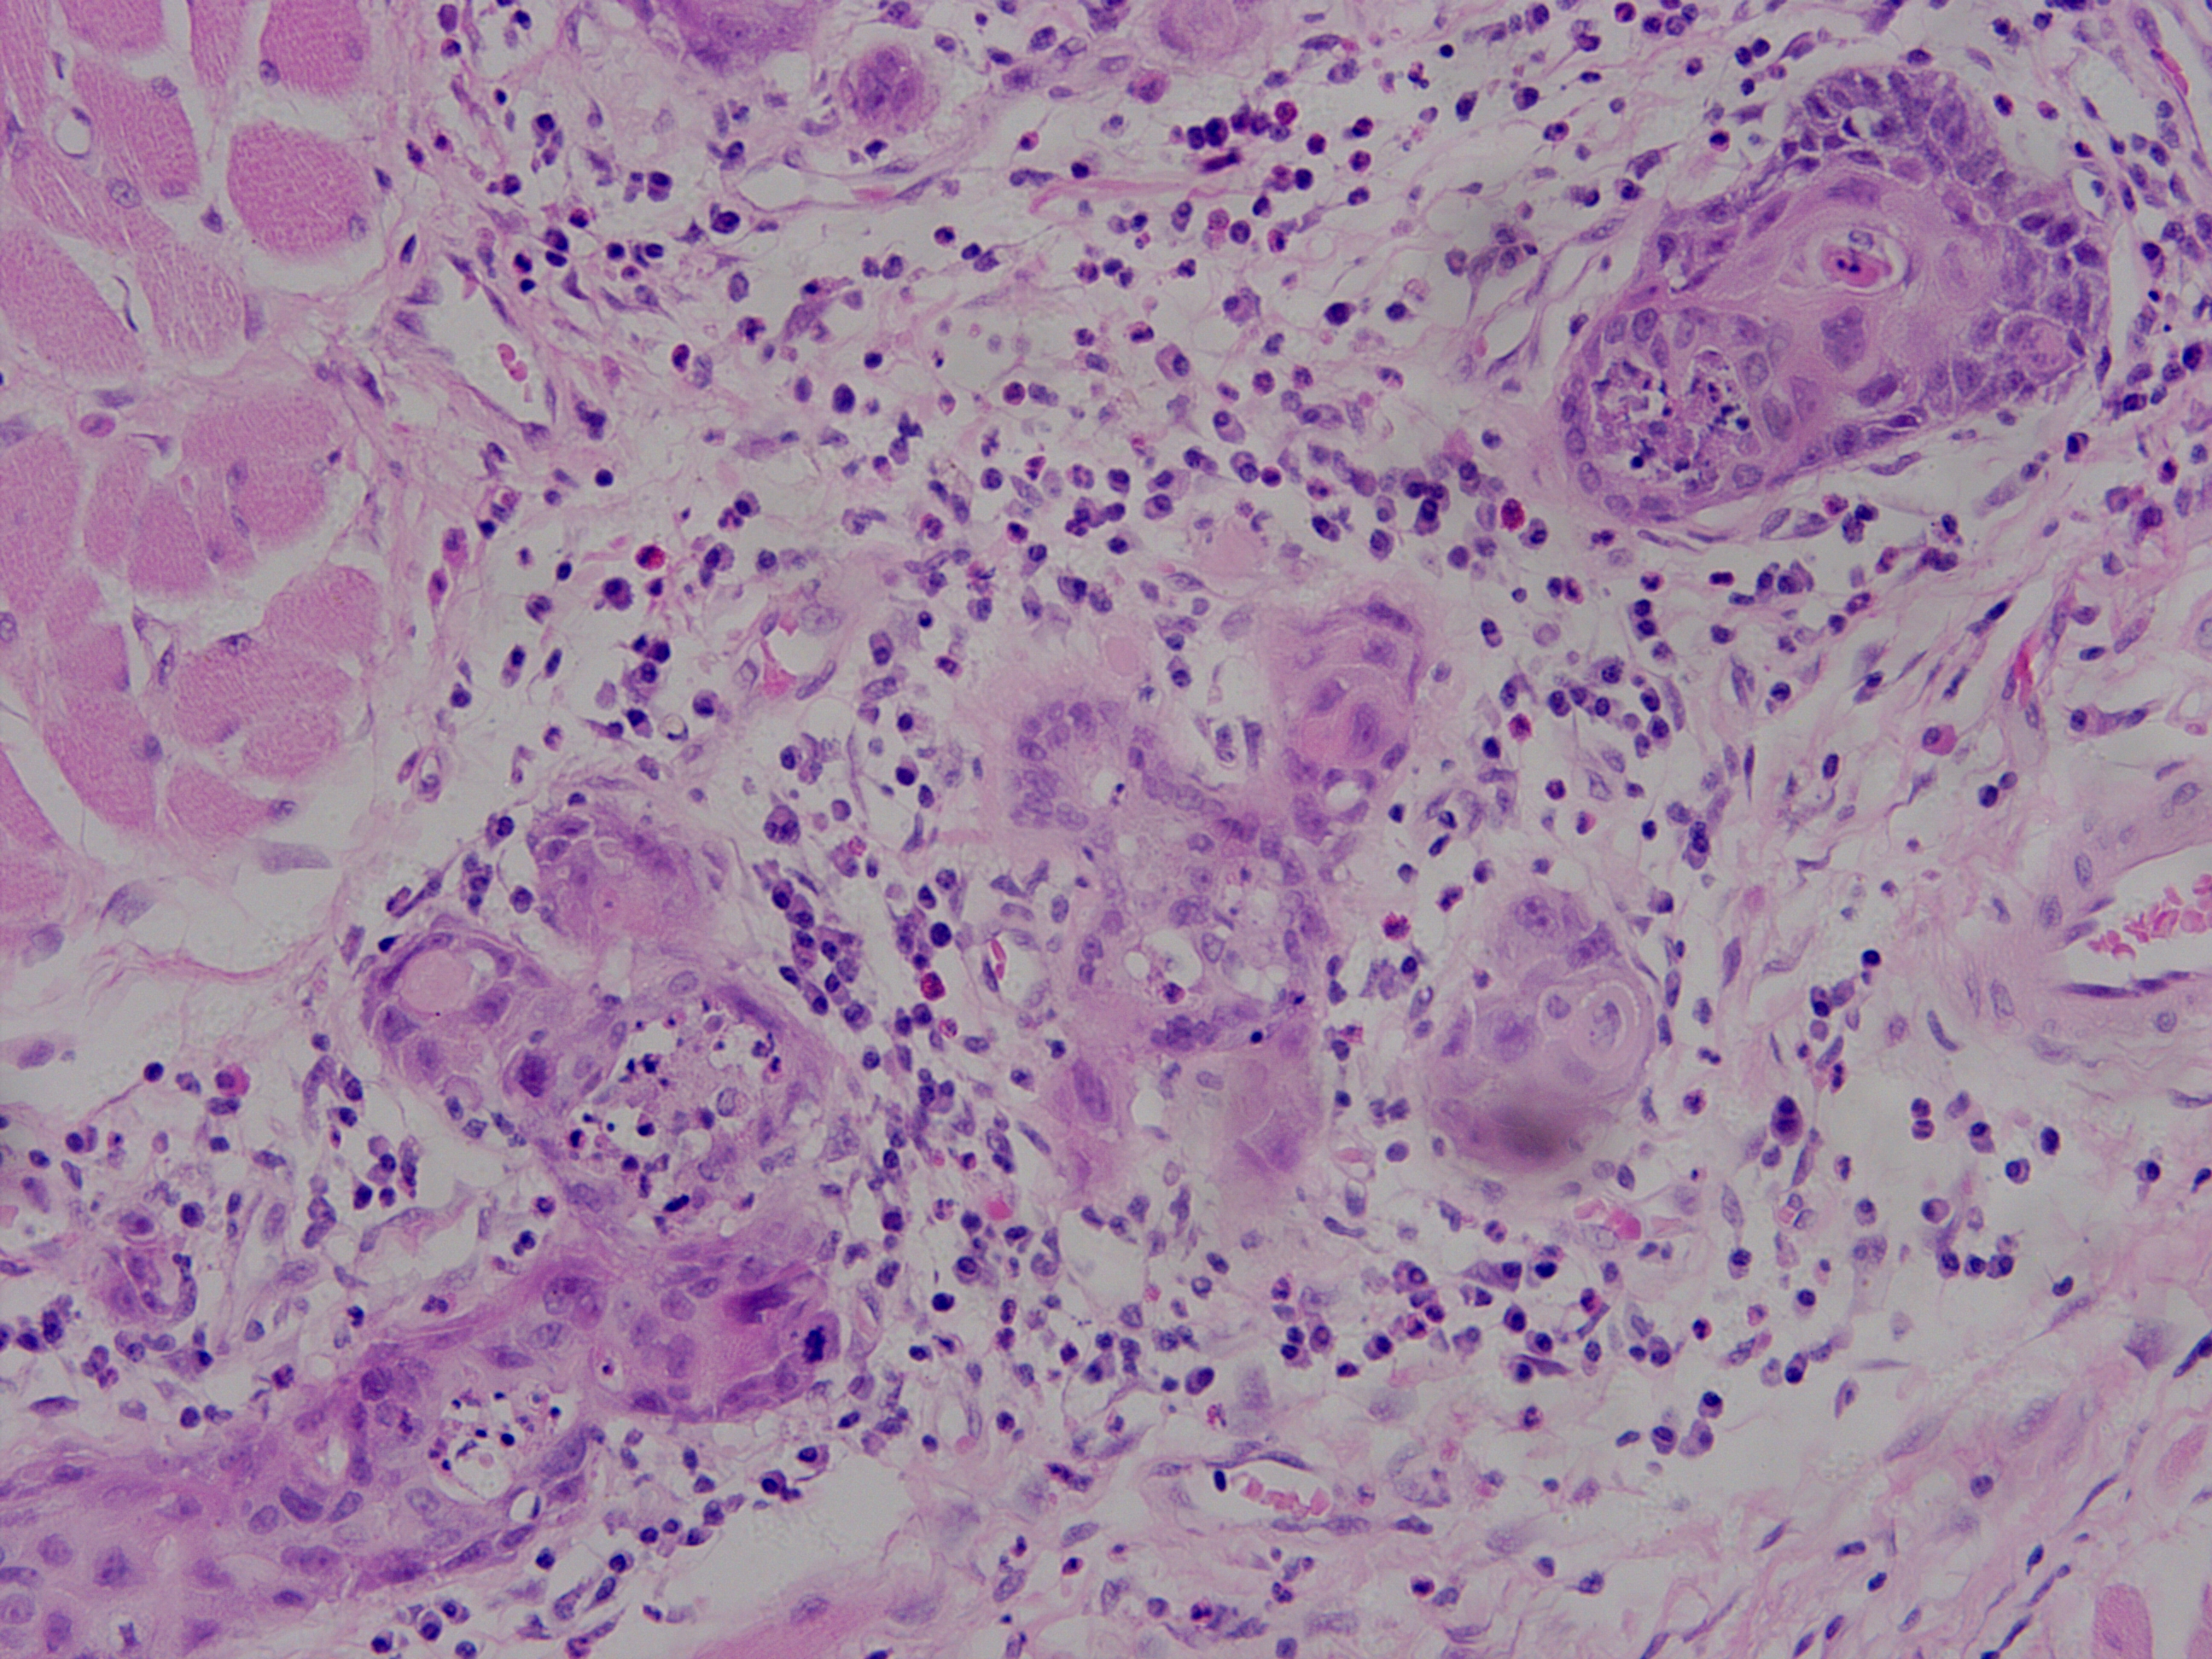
Image 1: H&E stain, original magnification ×200.
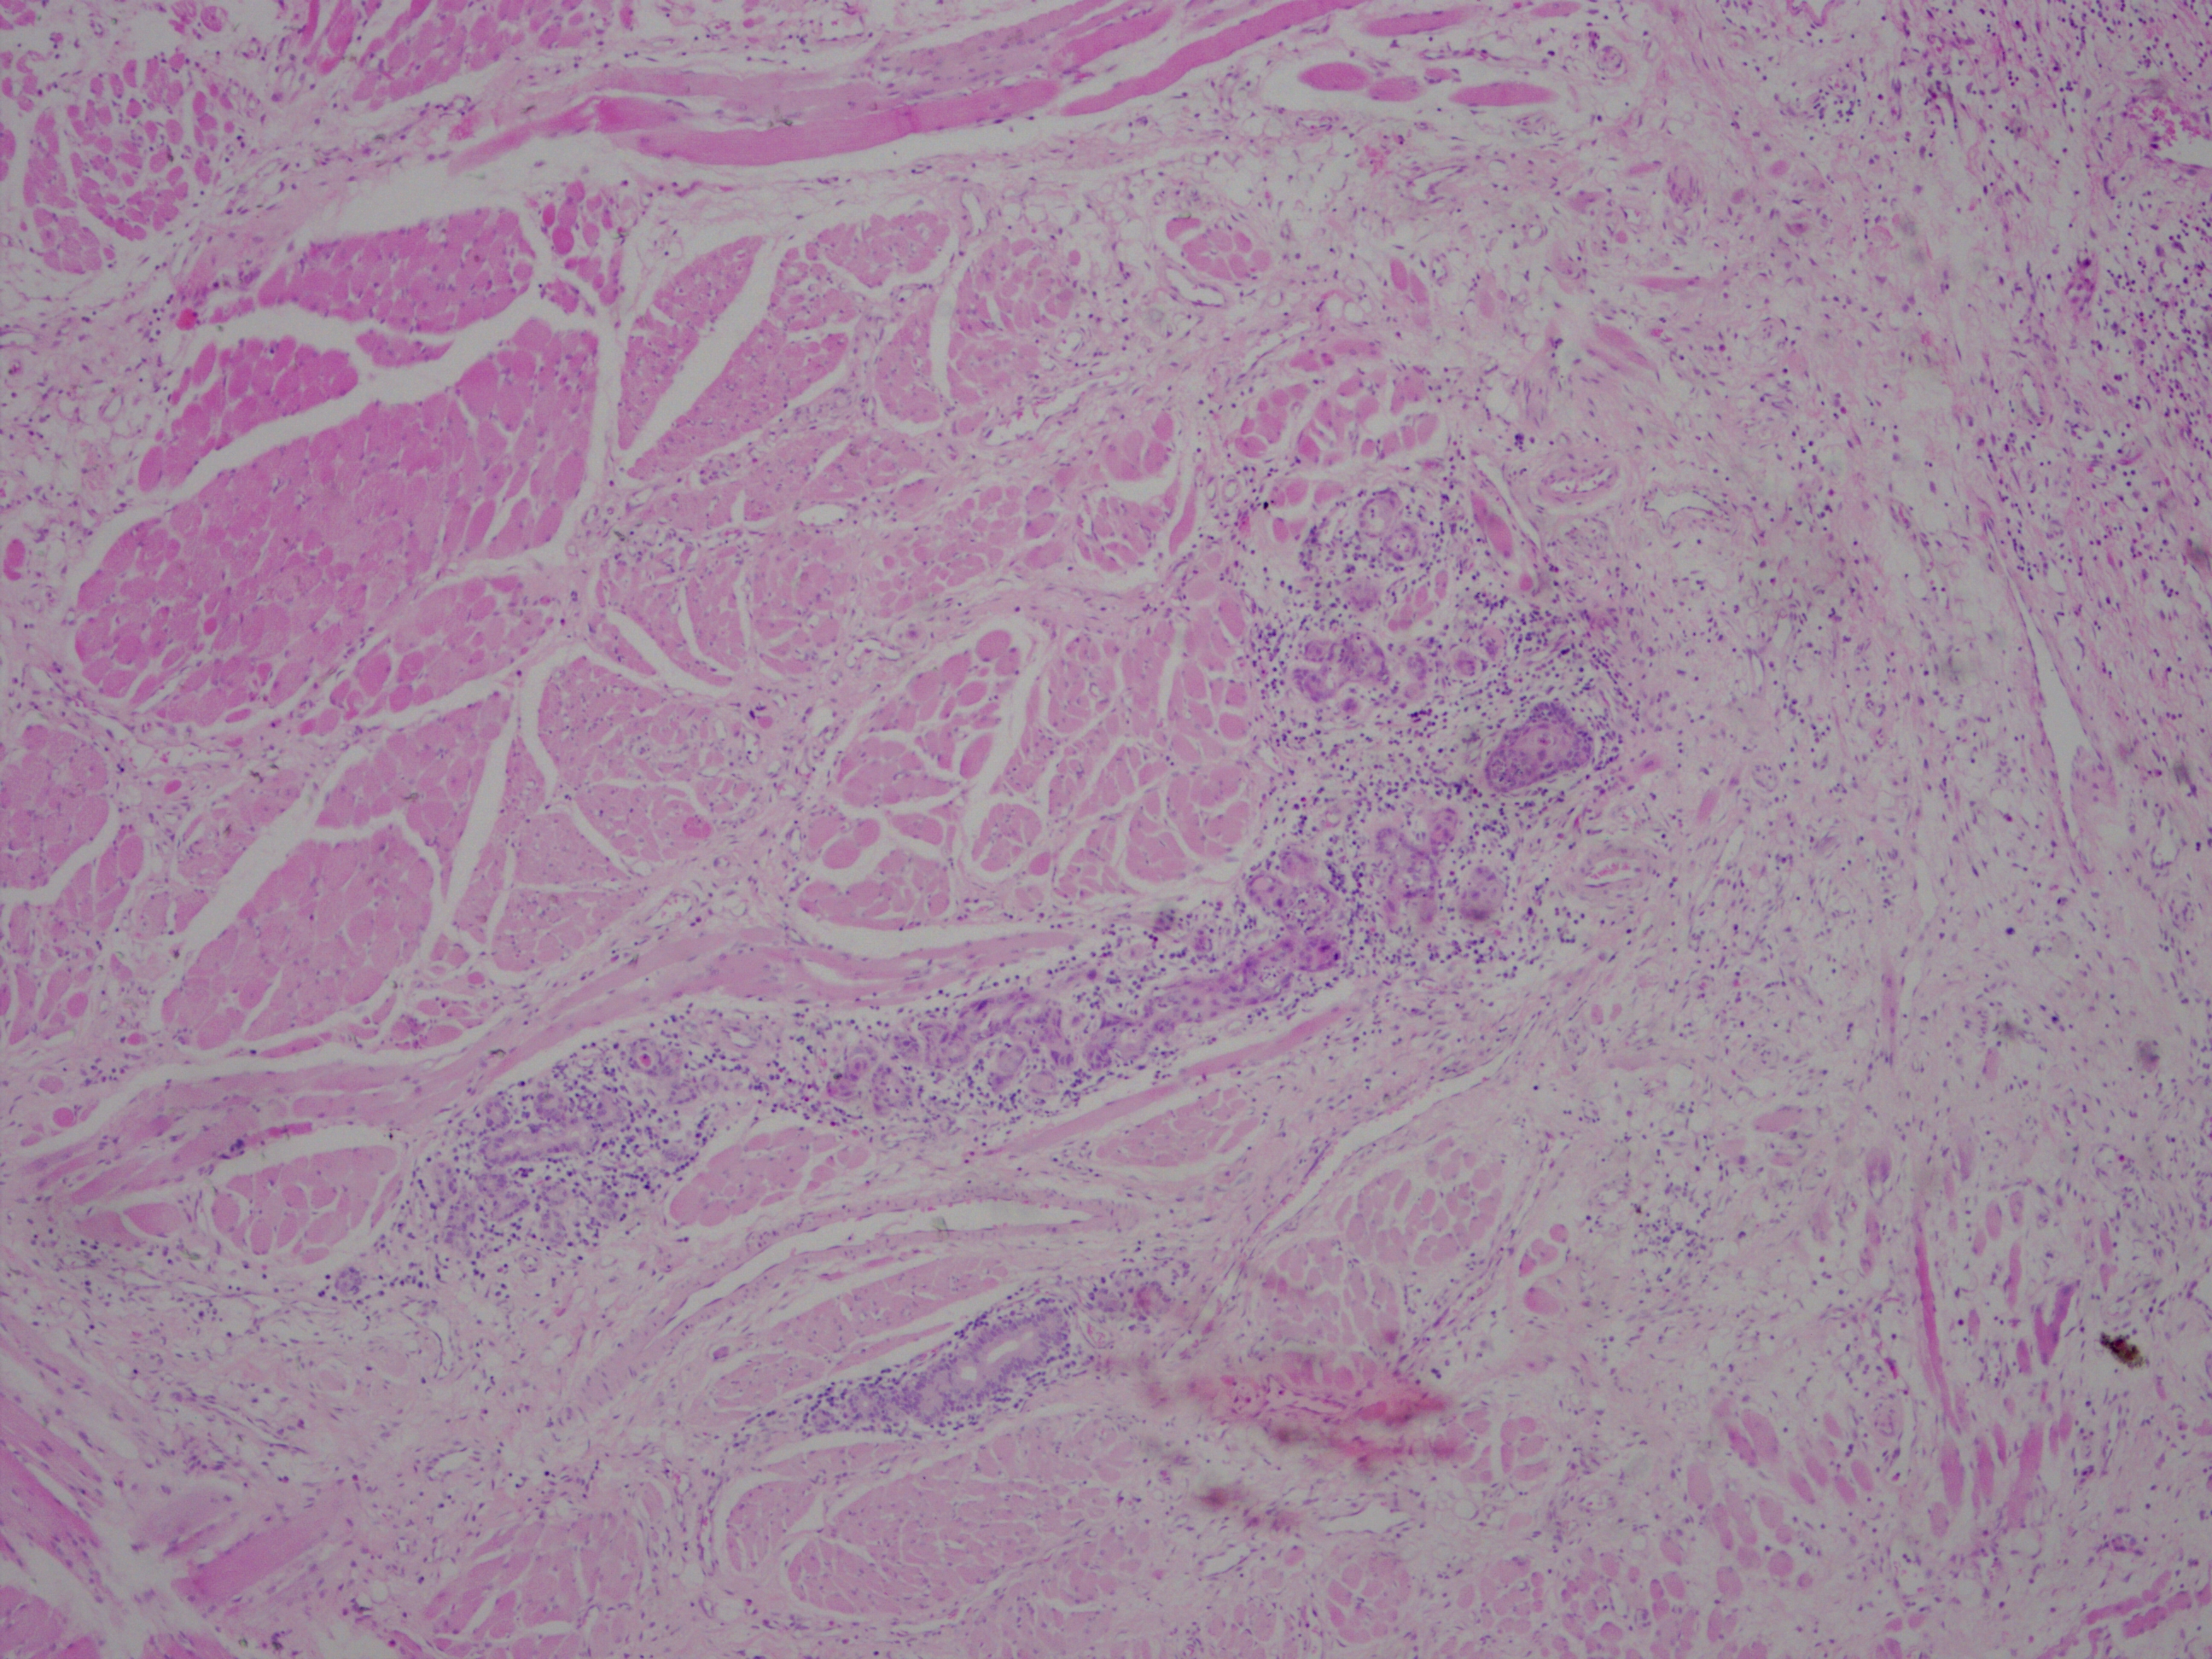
Image 2: H&E stain, original magnification ×40.
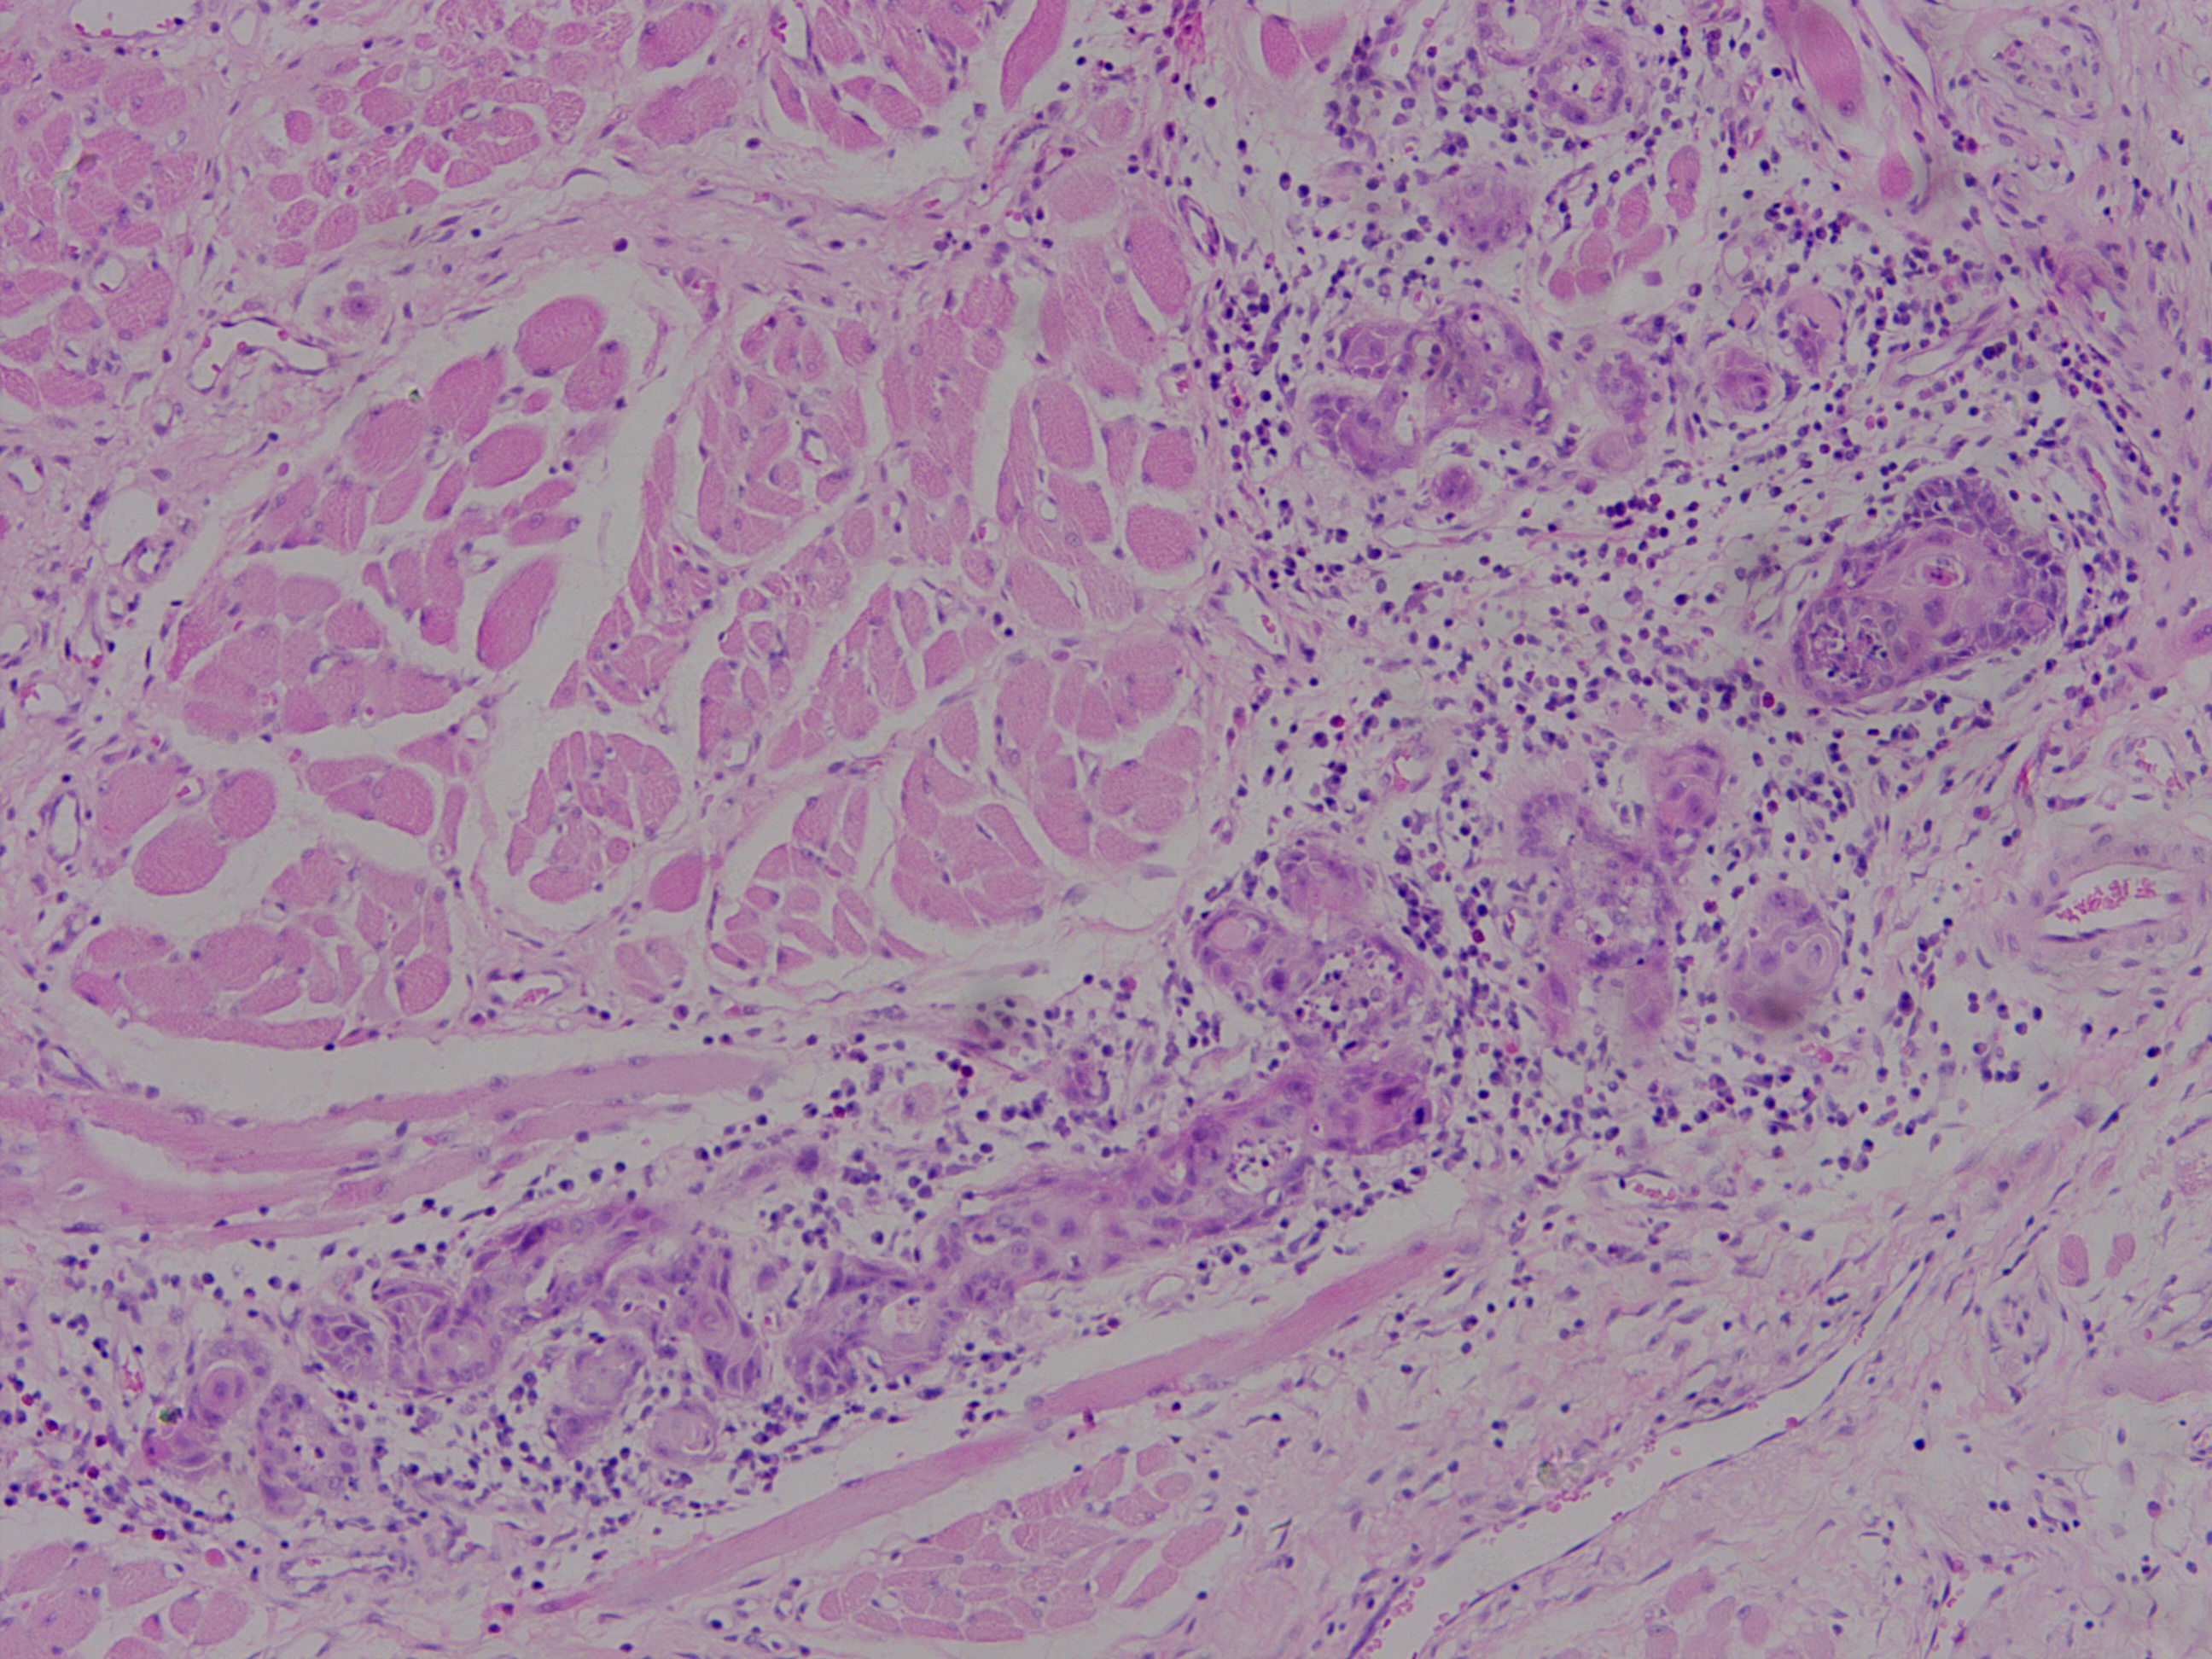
Image 3: H&E stain, original magnification ×100.
H&E-stained tissue from a patient who had surgery for a lesion of the tongue. The photos show the lesion.
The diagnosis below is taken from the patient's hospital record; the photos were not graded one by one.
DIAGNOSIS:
Oral squamous cell carcinoma, well differentiated.